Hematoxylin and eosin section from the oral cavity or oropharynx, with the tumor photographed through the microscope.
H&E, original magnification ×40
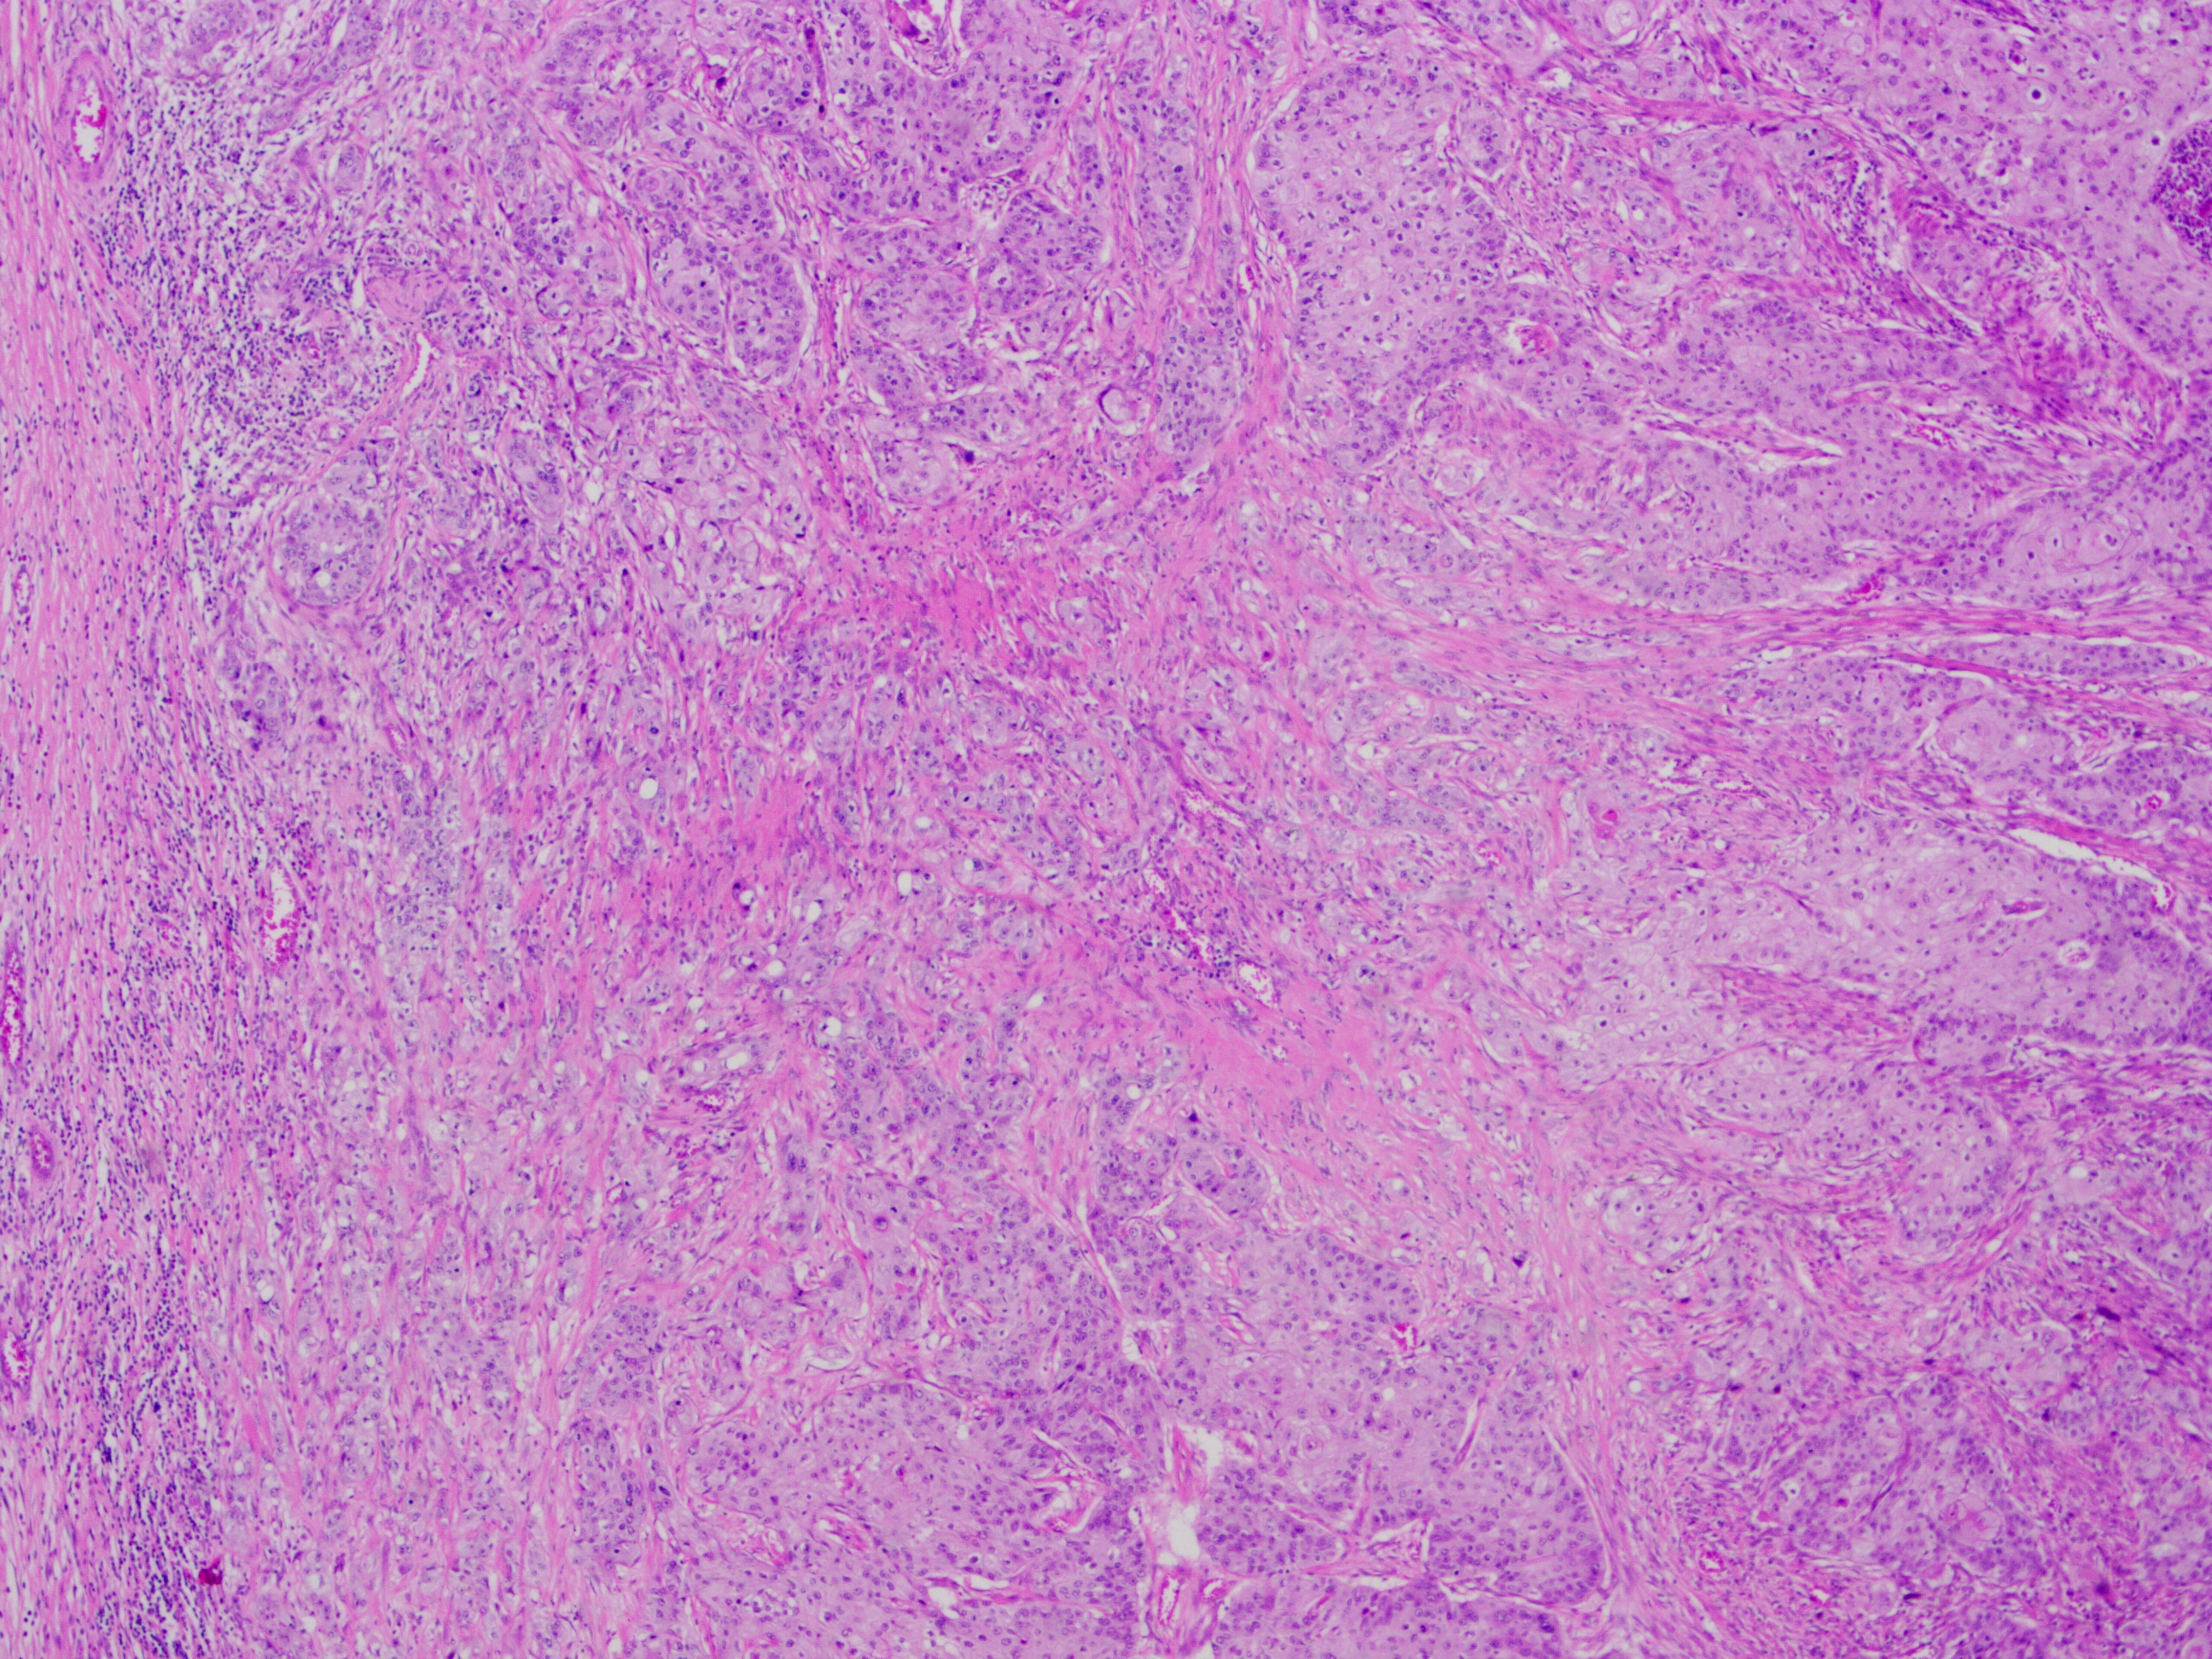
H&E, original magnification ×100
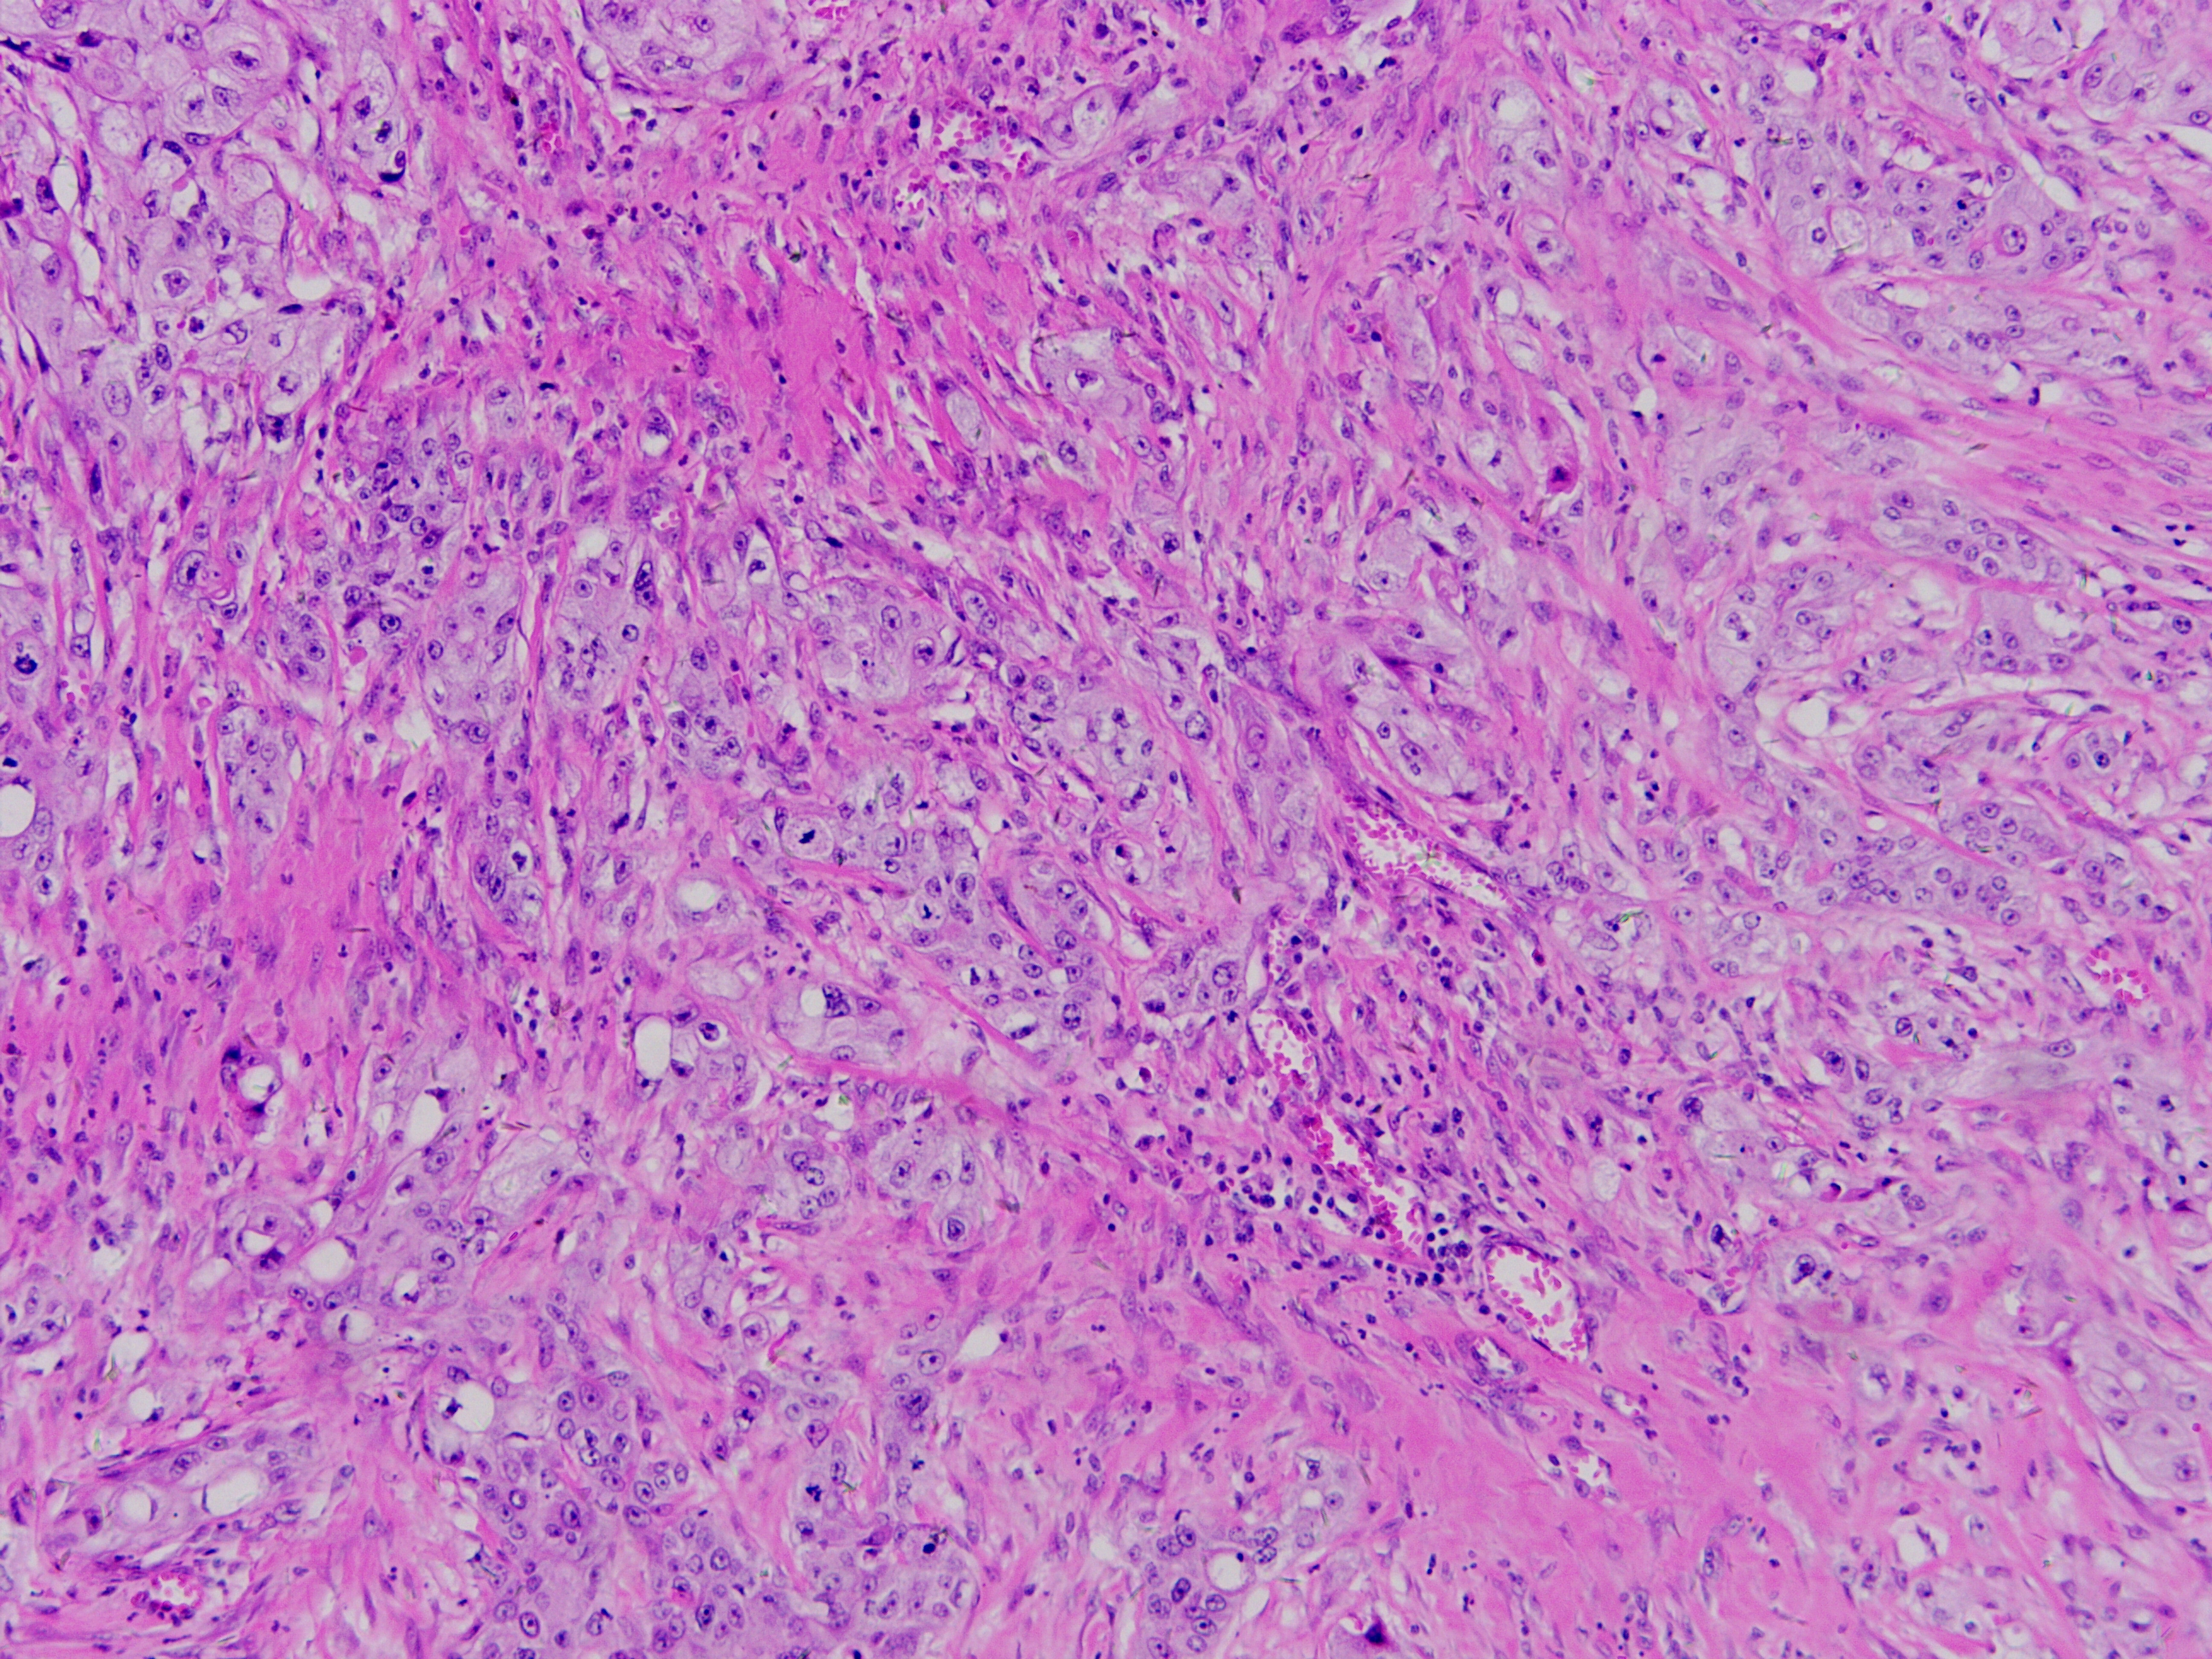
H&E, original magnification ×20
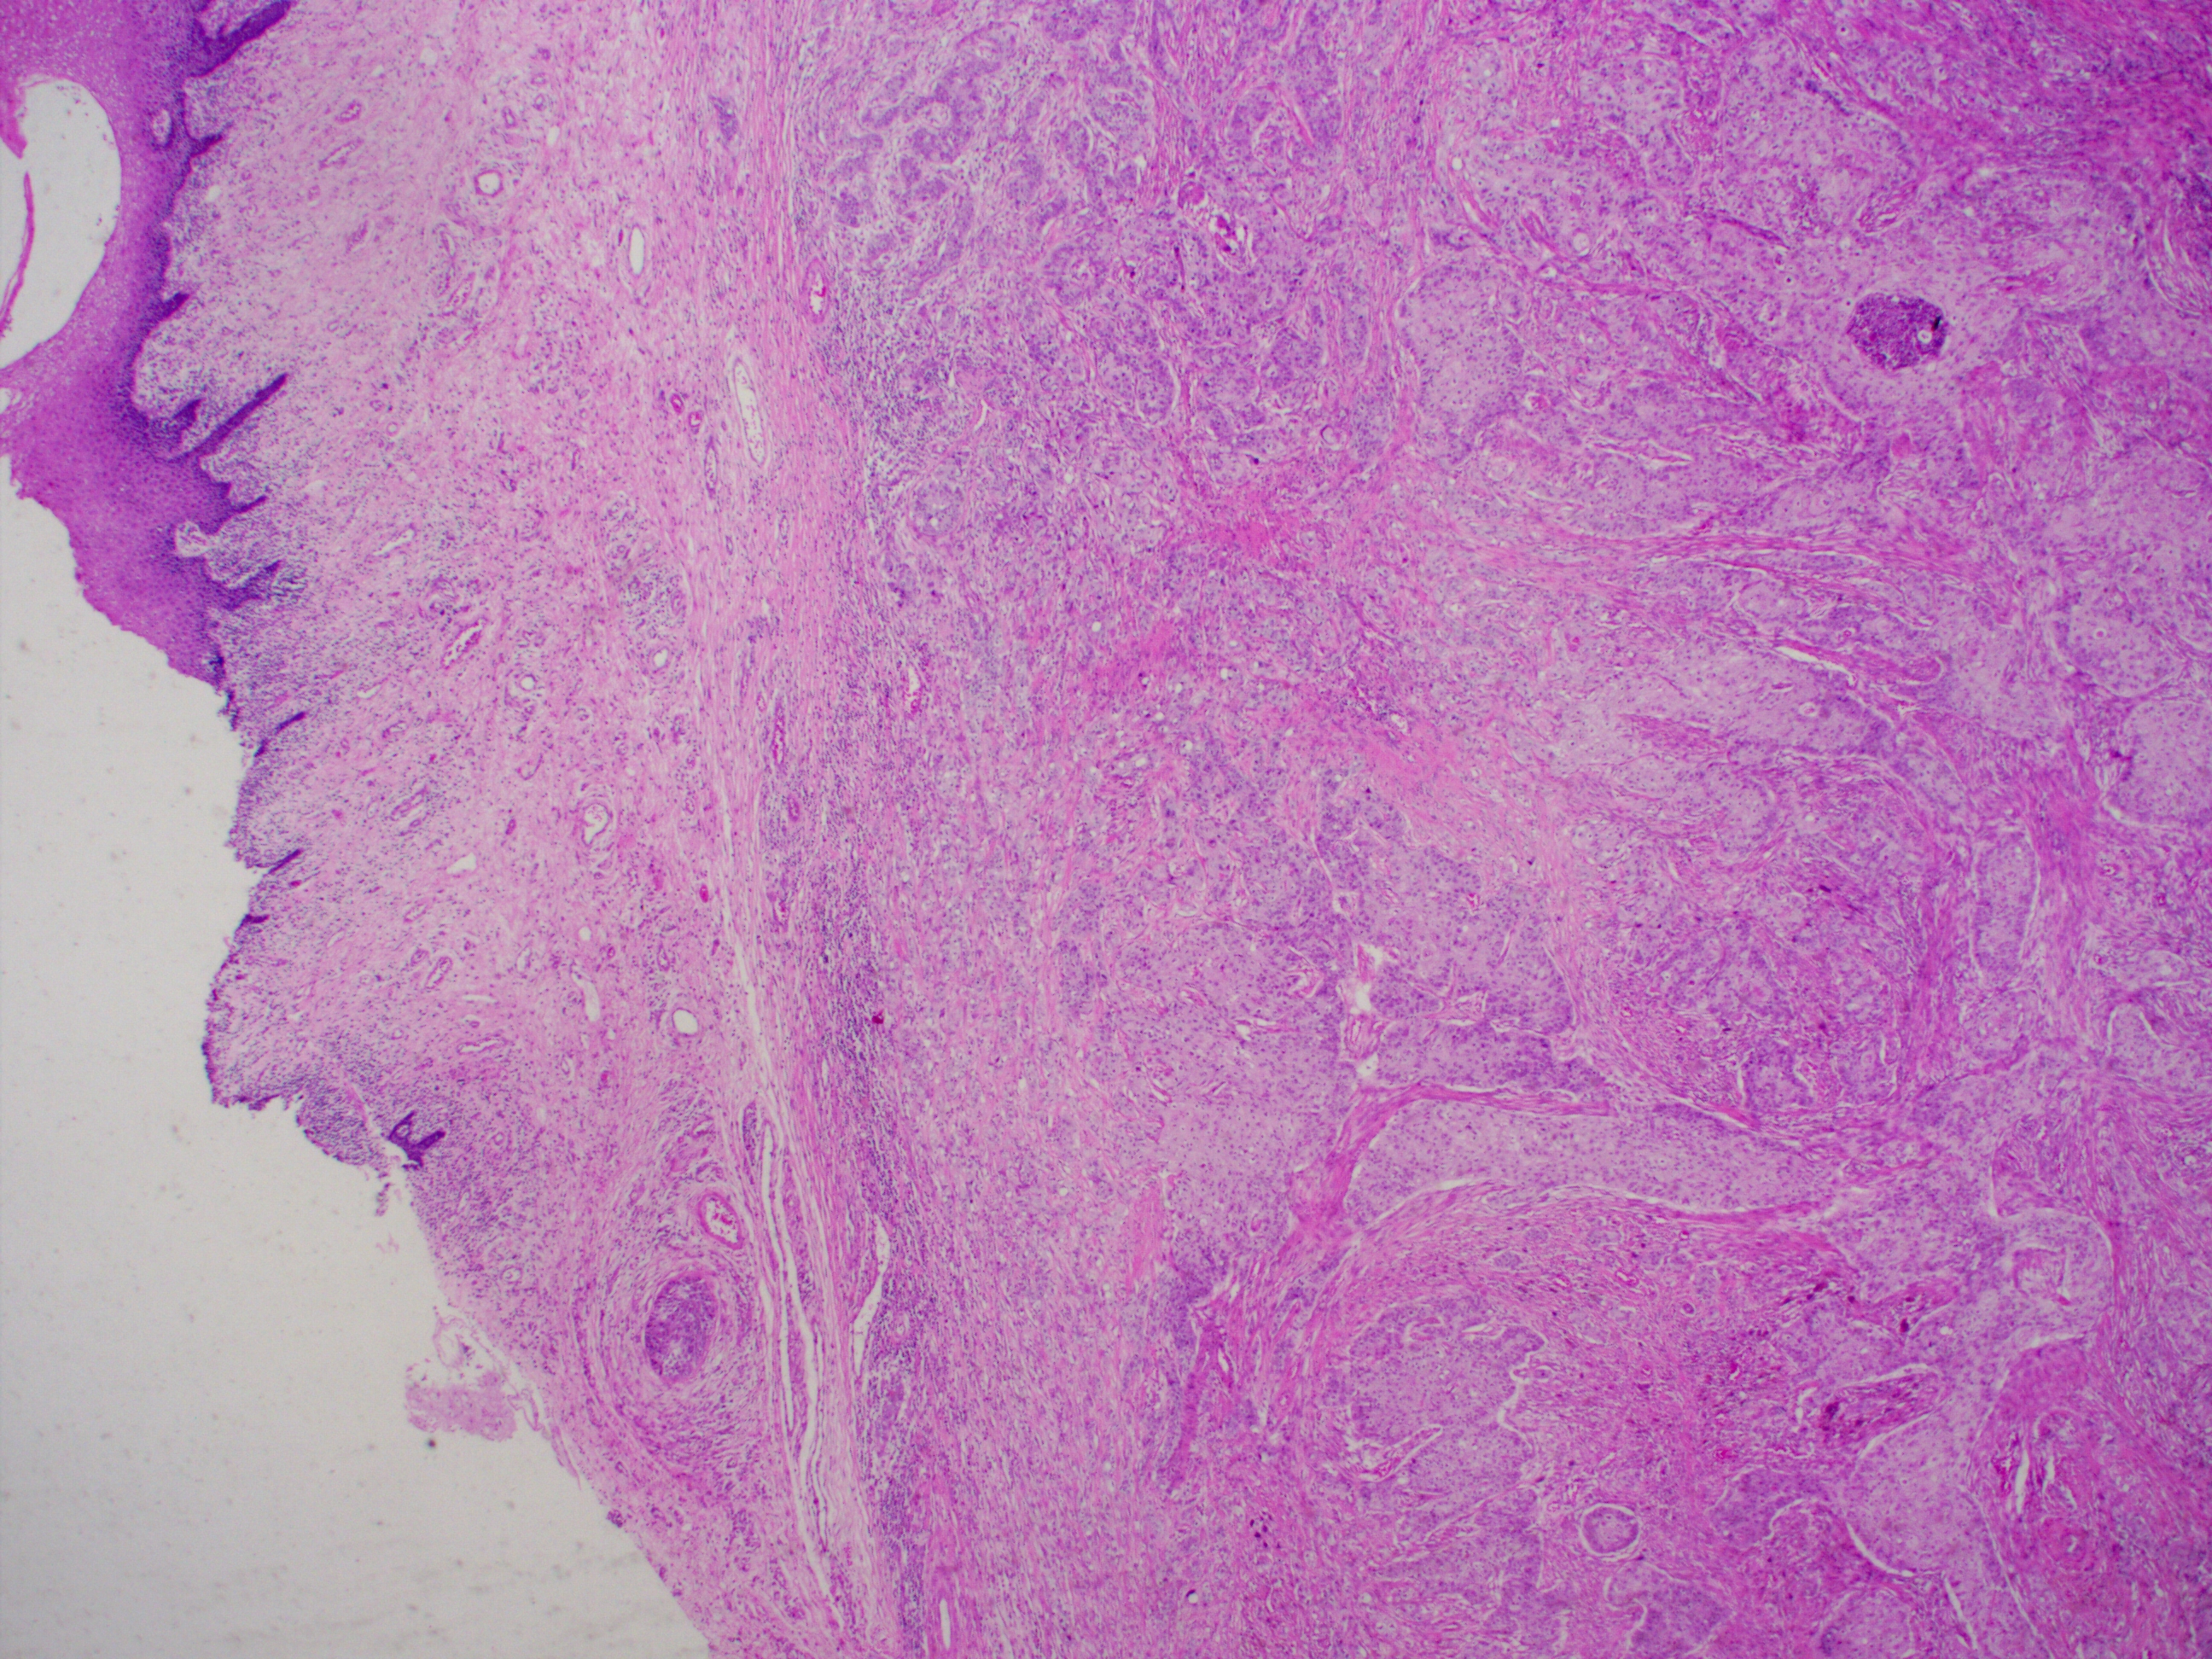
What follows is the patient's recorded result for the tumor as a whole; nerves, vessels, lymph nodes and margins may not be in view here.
{
  "diagnosis": "squamous cell carcinoma",
  "differentiation": "moderately differentiated",
  "recorded_in_chart": {
    "vascular_invasion": false,
    "perineural_invasion": false,
    "lymph_node_metastasis": false,
    "surgical_margin": "clear of tumor"
  }
}